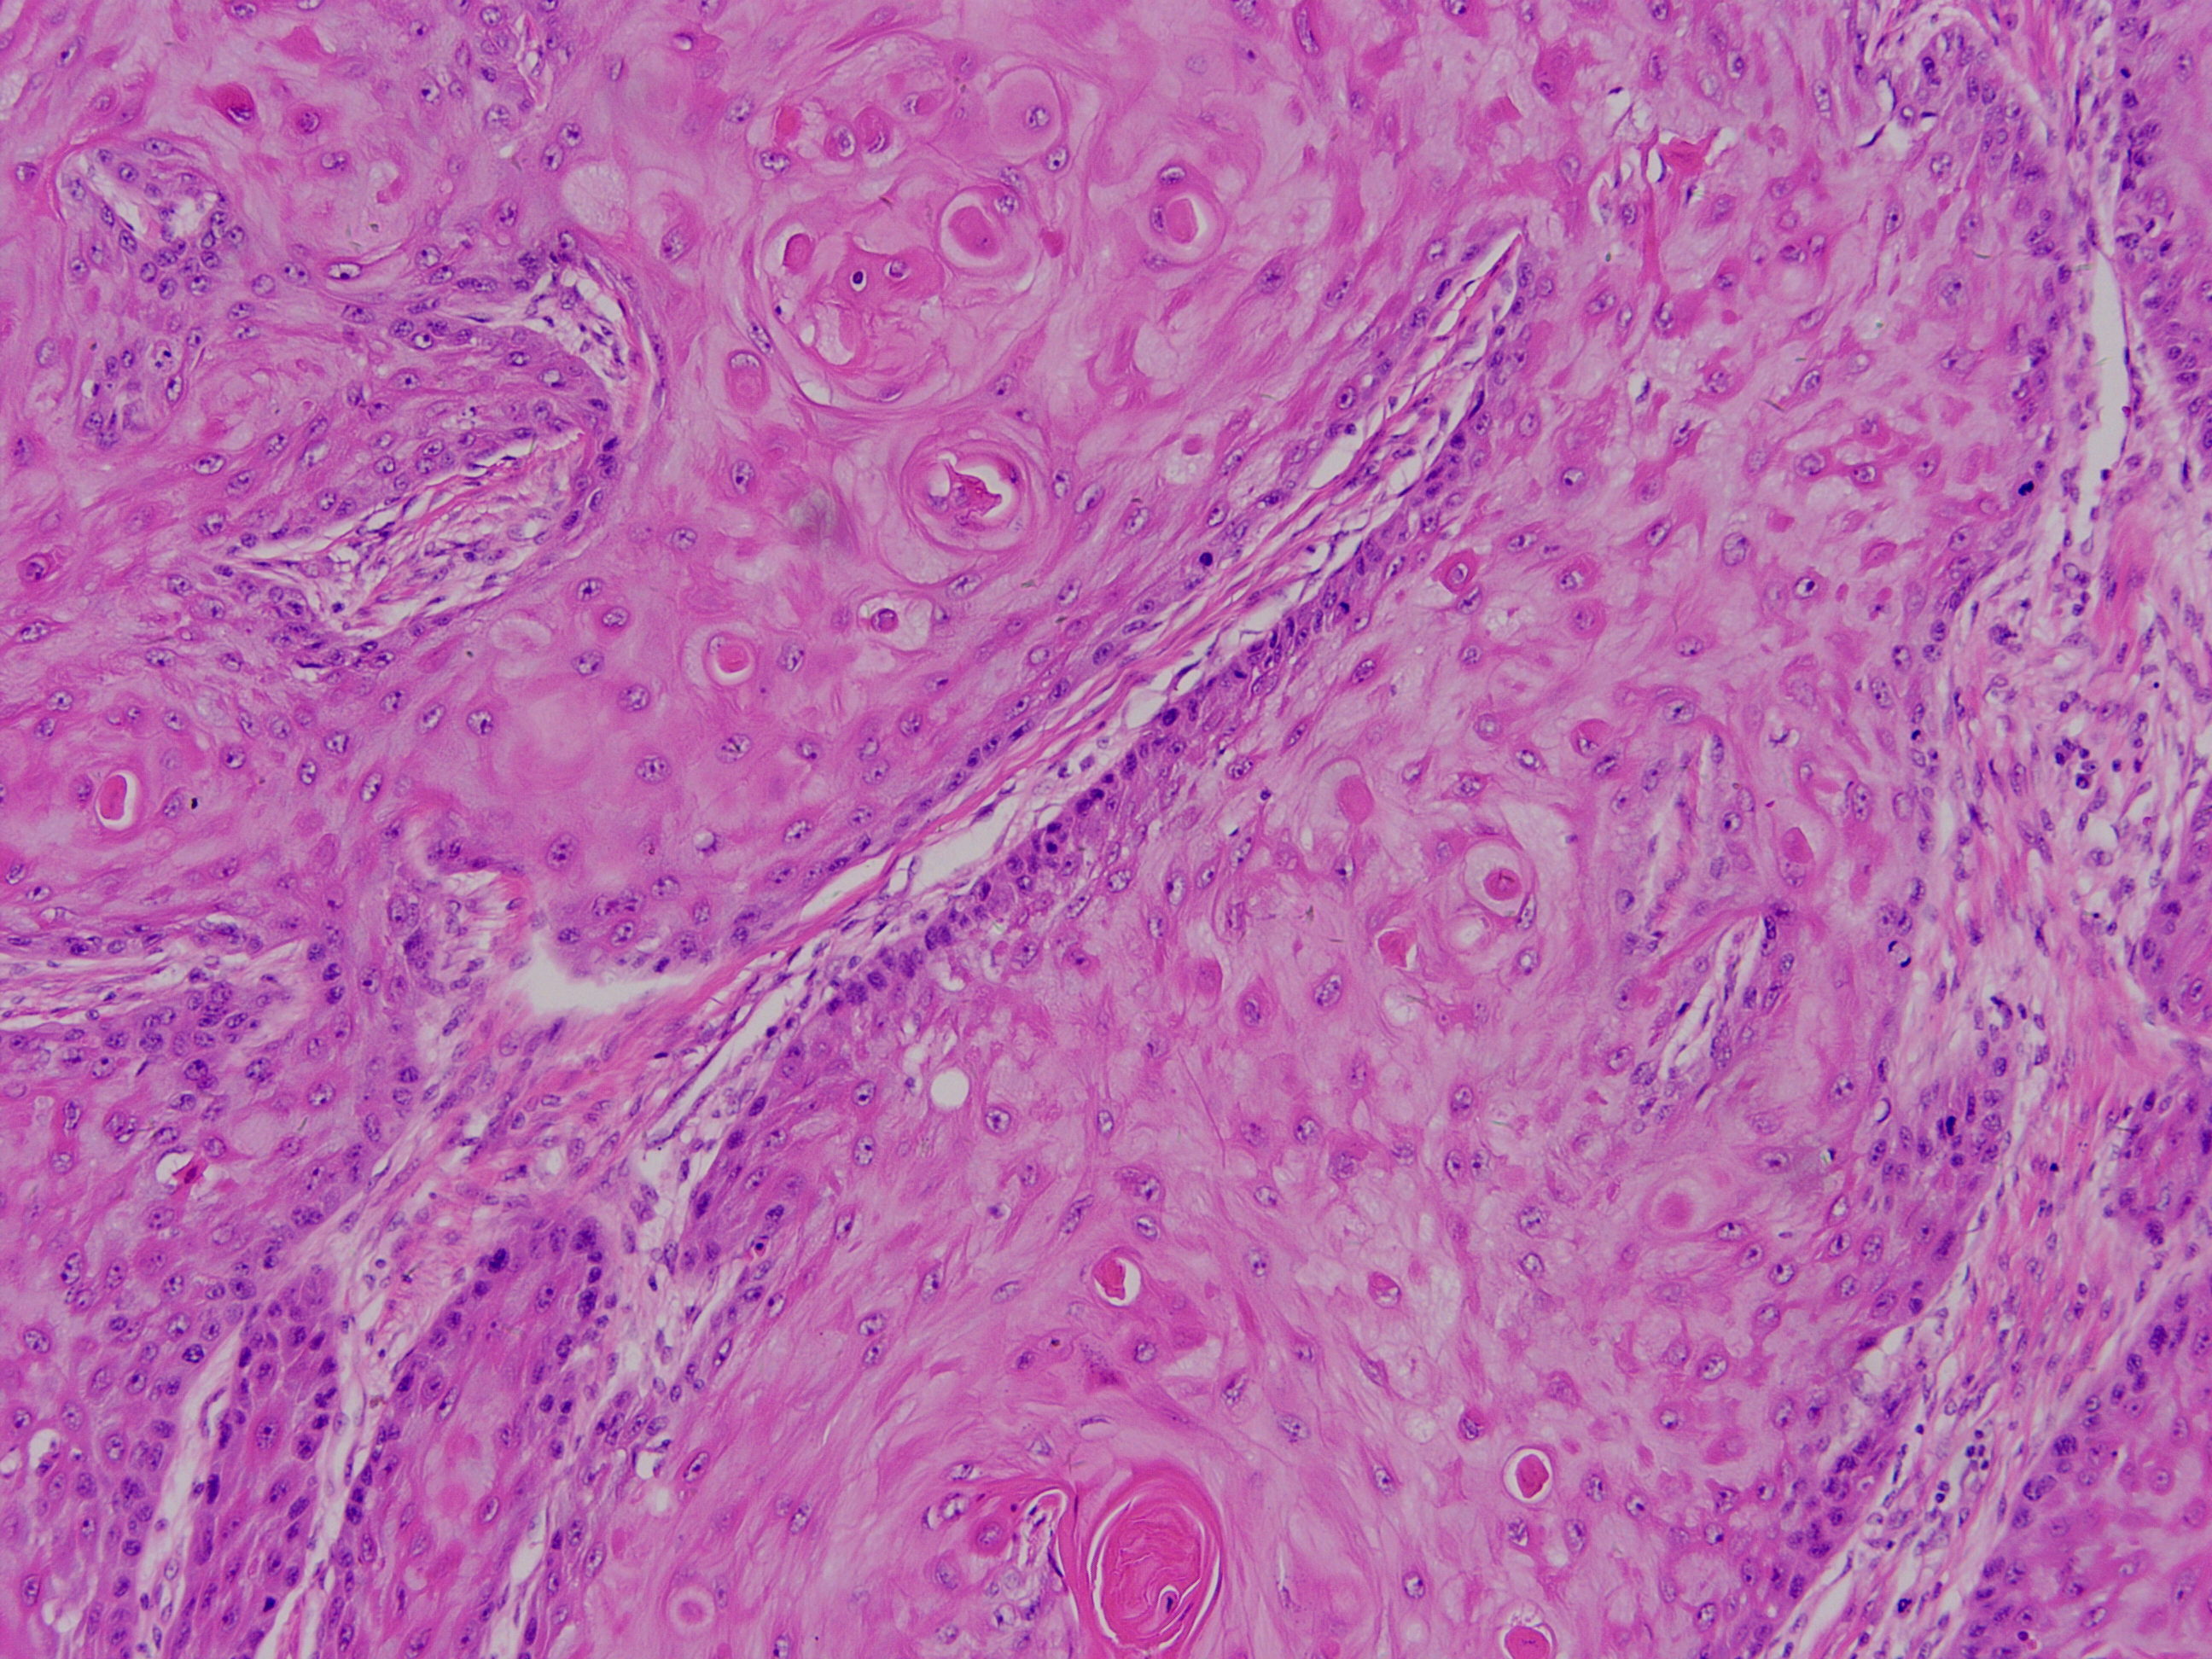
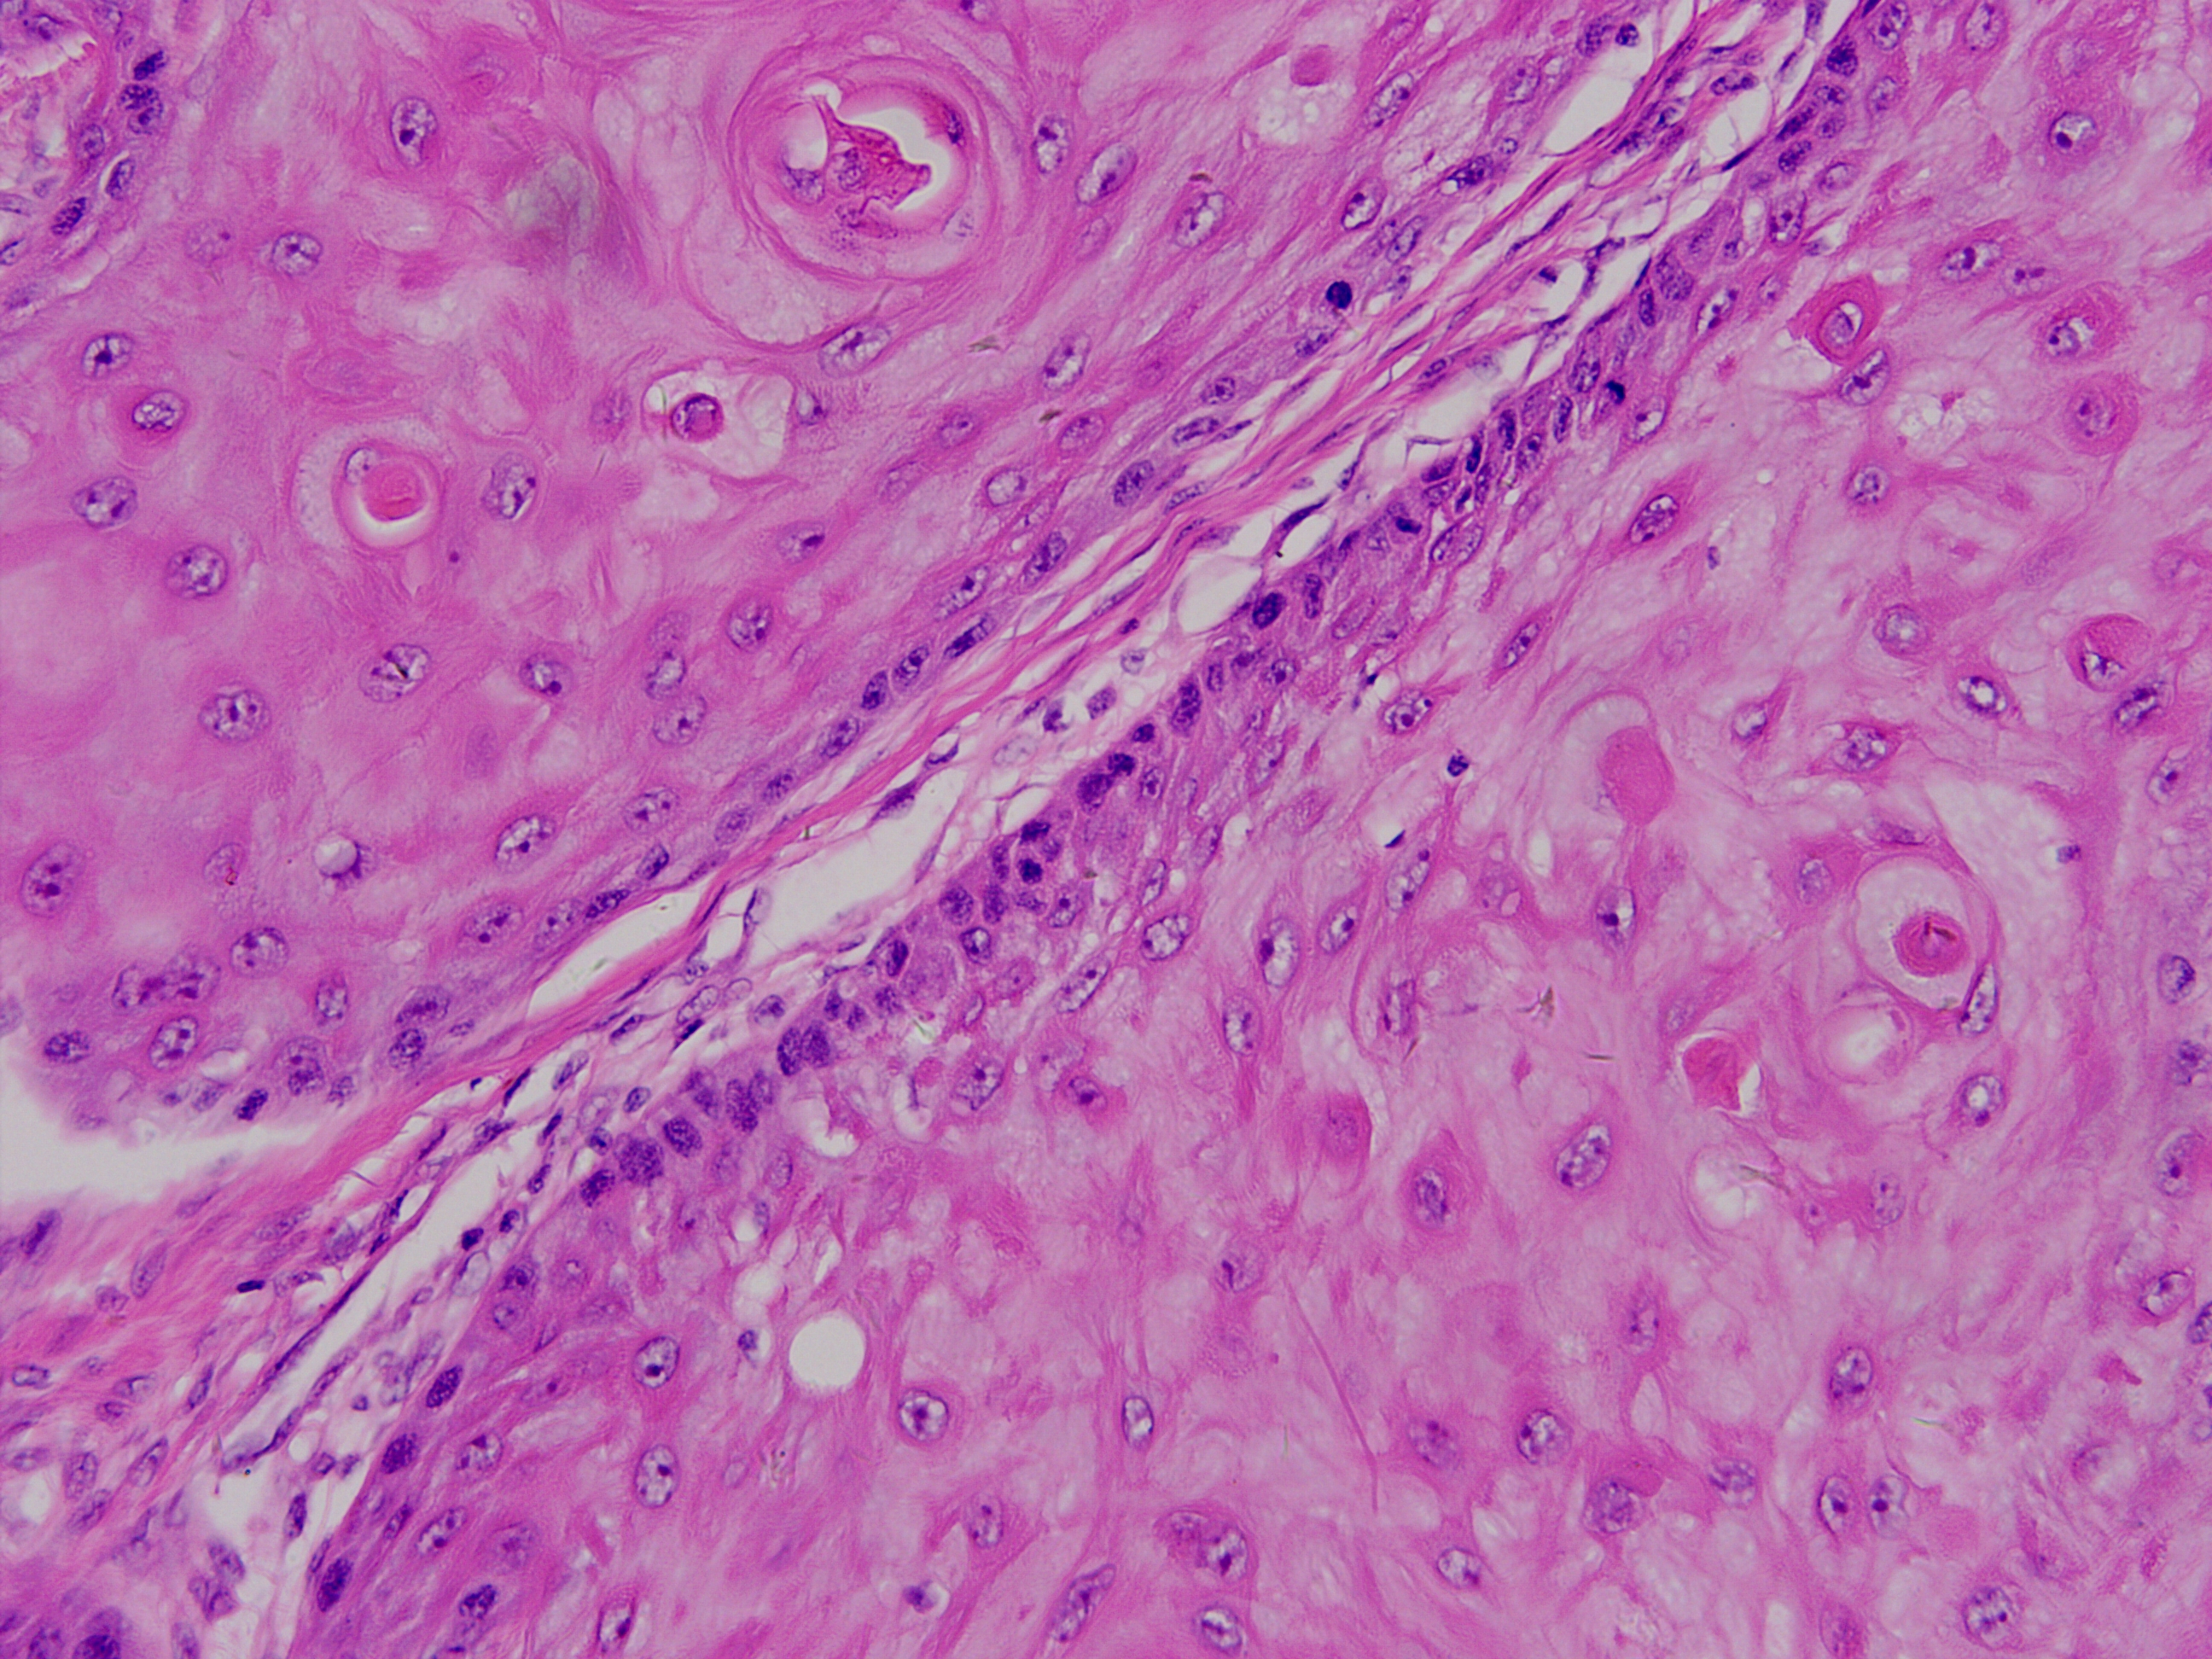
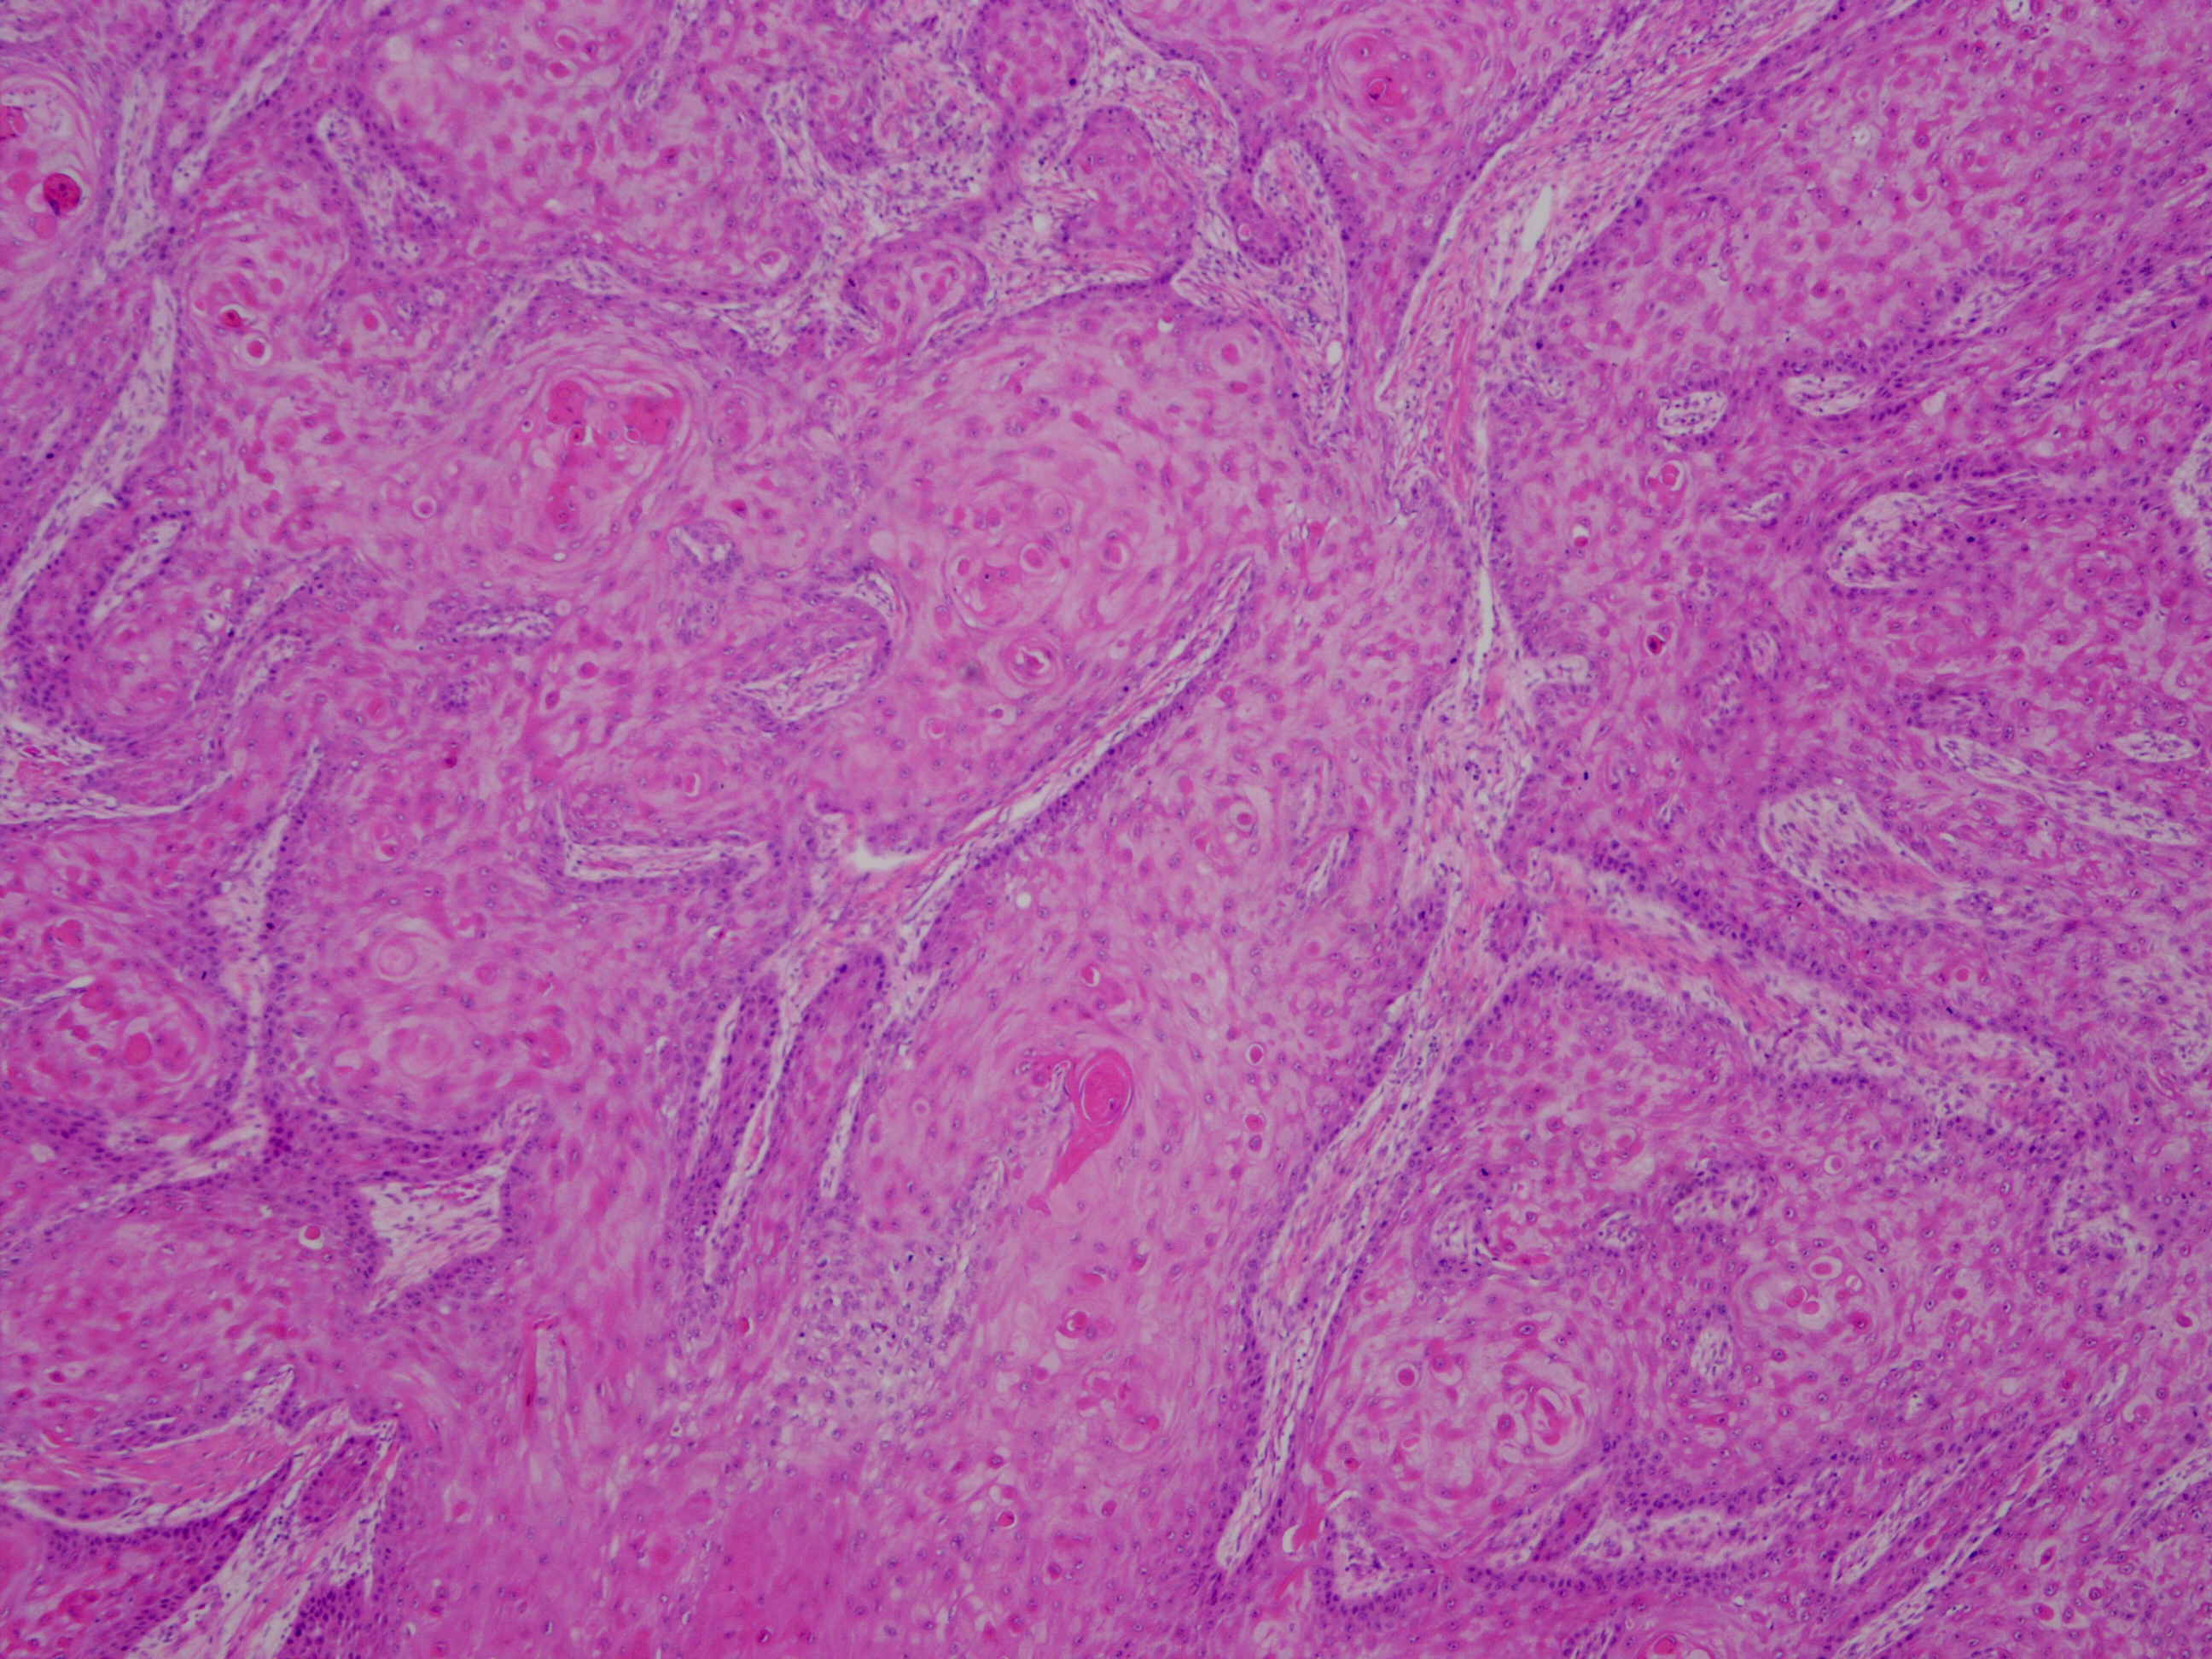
Paraffin section from the gingiva or jaw, H&E: three views of one area from the core of the tumor at original magnifications of x100, x200 and x40, in that order.
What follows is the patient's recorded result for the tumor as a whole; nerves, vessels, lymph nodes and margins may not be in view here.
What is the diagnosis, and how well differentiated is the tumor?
Oral squamous cell carcinoma, moderately differentiated.
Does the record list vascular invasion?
No, none was recorded.
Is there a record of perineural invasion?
No, none was recorded.
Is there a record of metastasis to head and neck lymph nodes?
No, none was recorded.
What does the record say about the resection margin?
Clear of tumor.